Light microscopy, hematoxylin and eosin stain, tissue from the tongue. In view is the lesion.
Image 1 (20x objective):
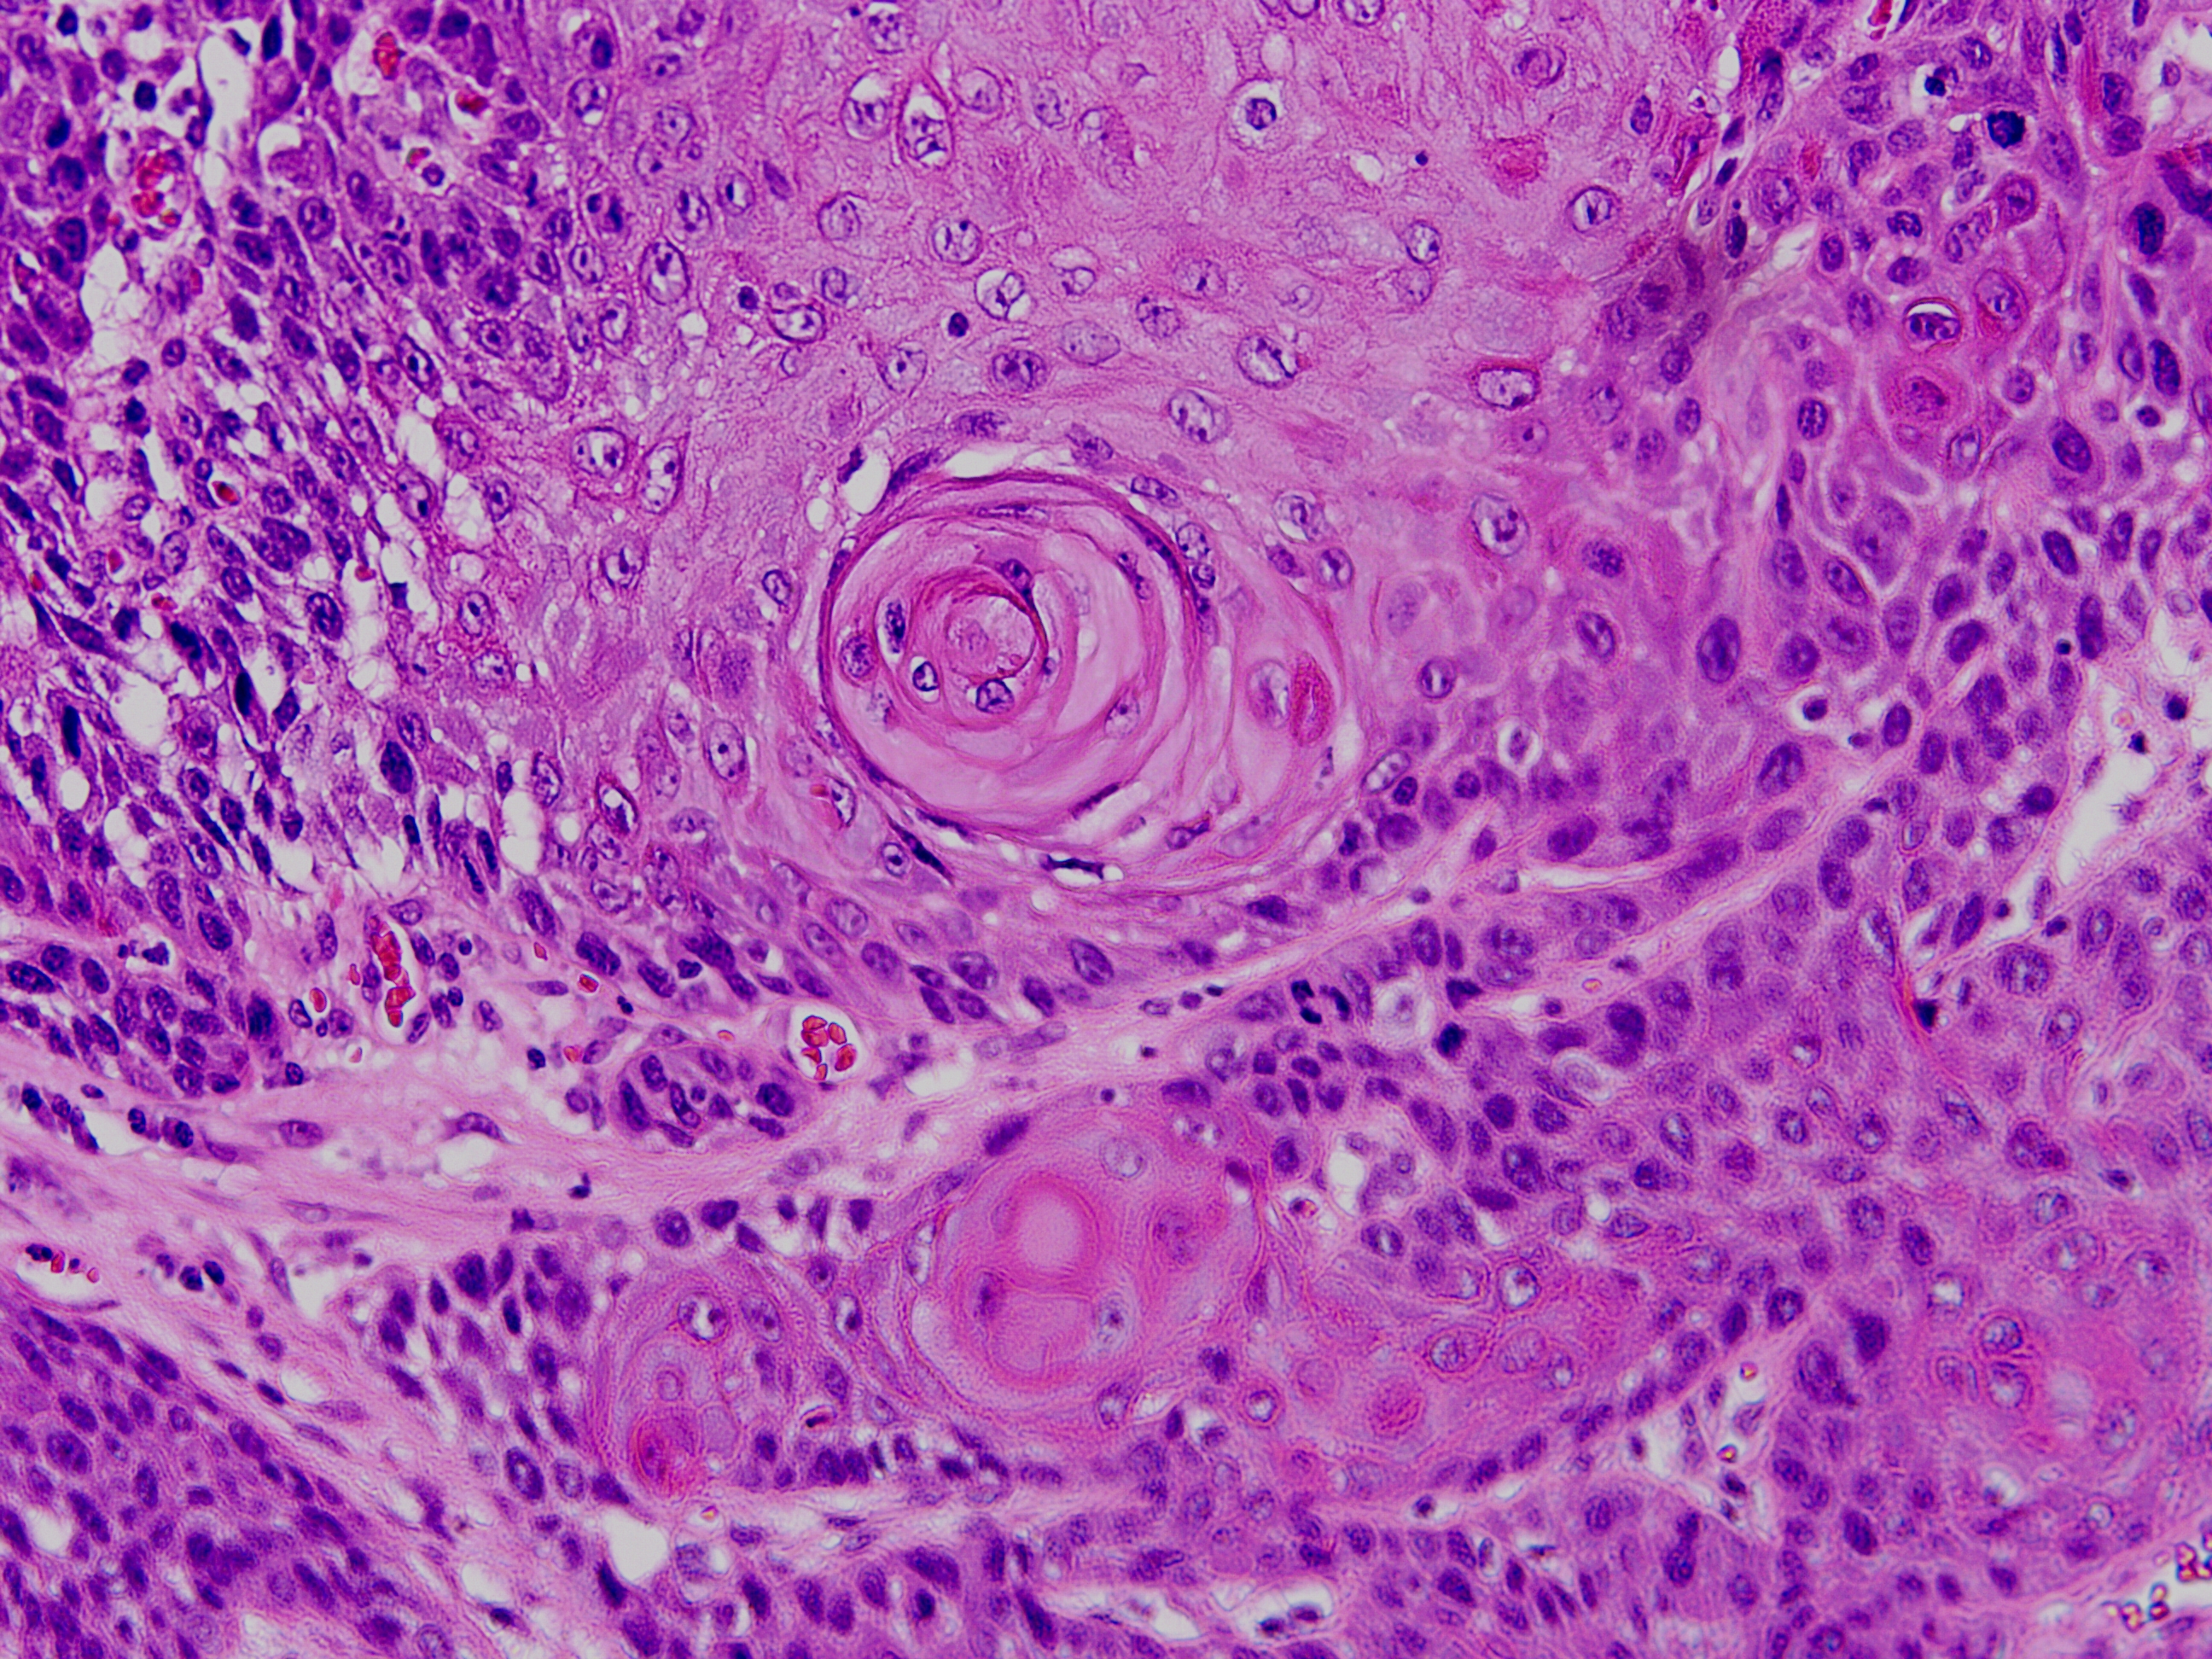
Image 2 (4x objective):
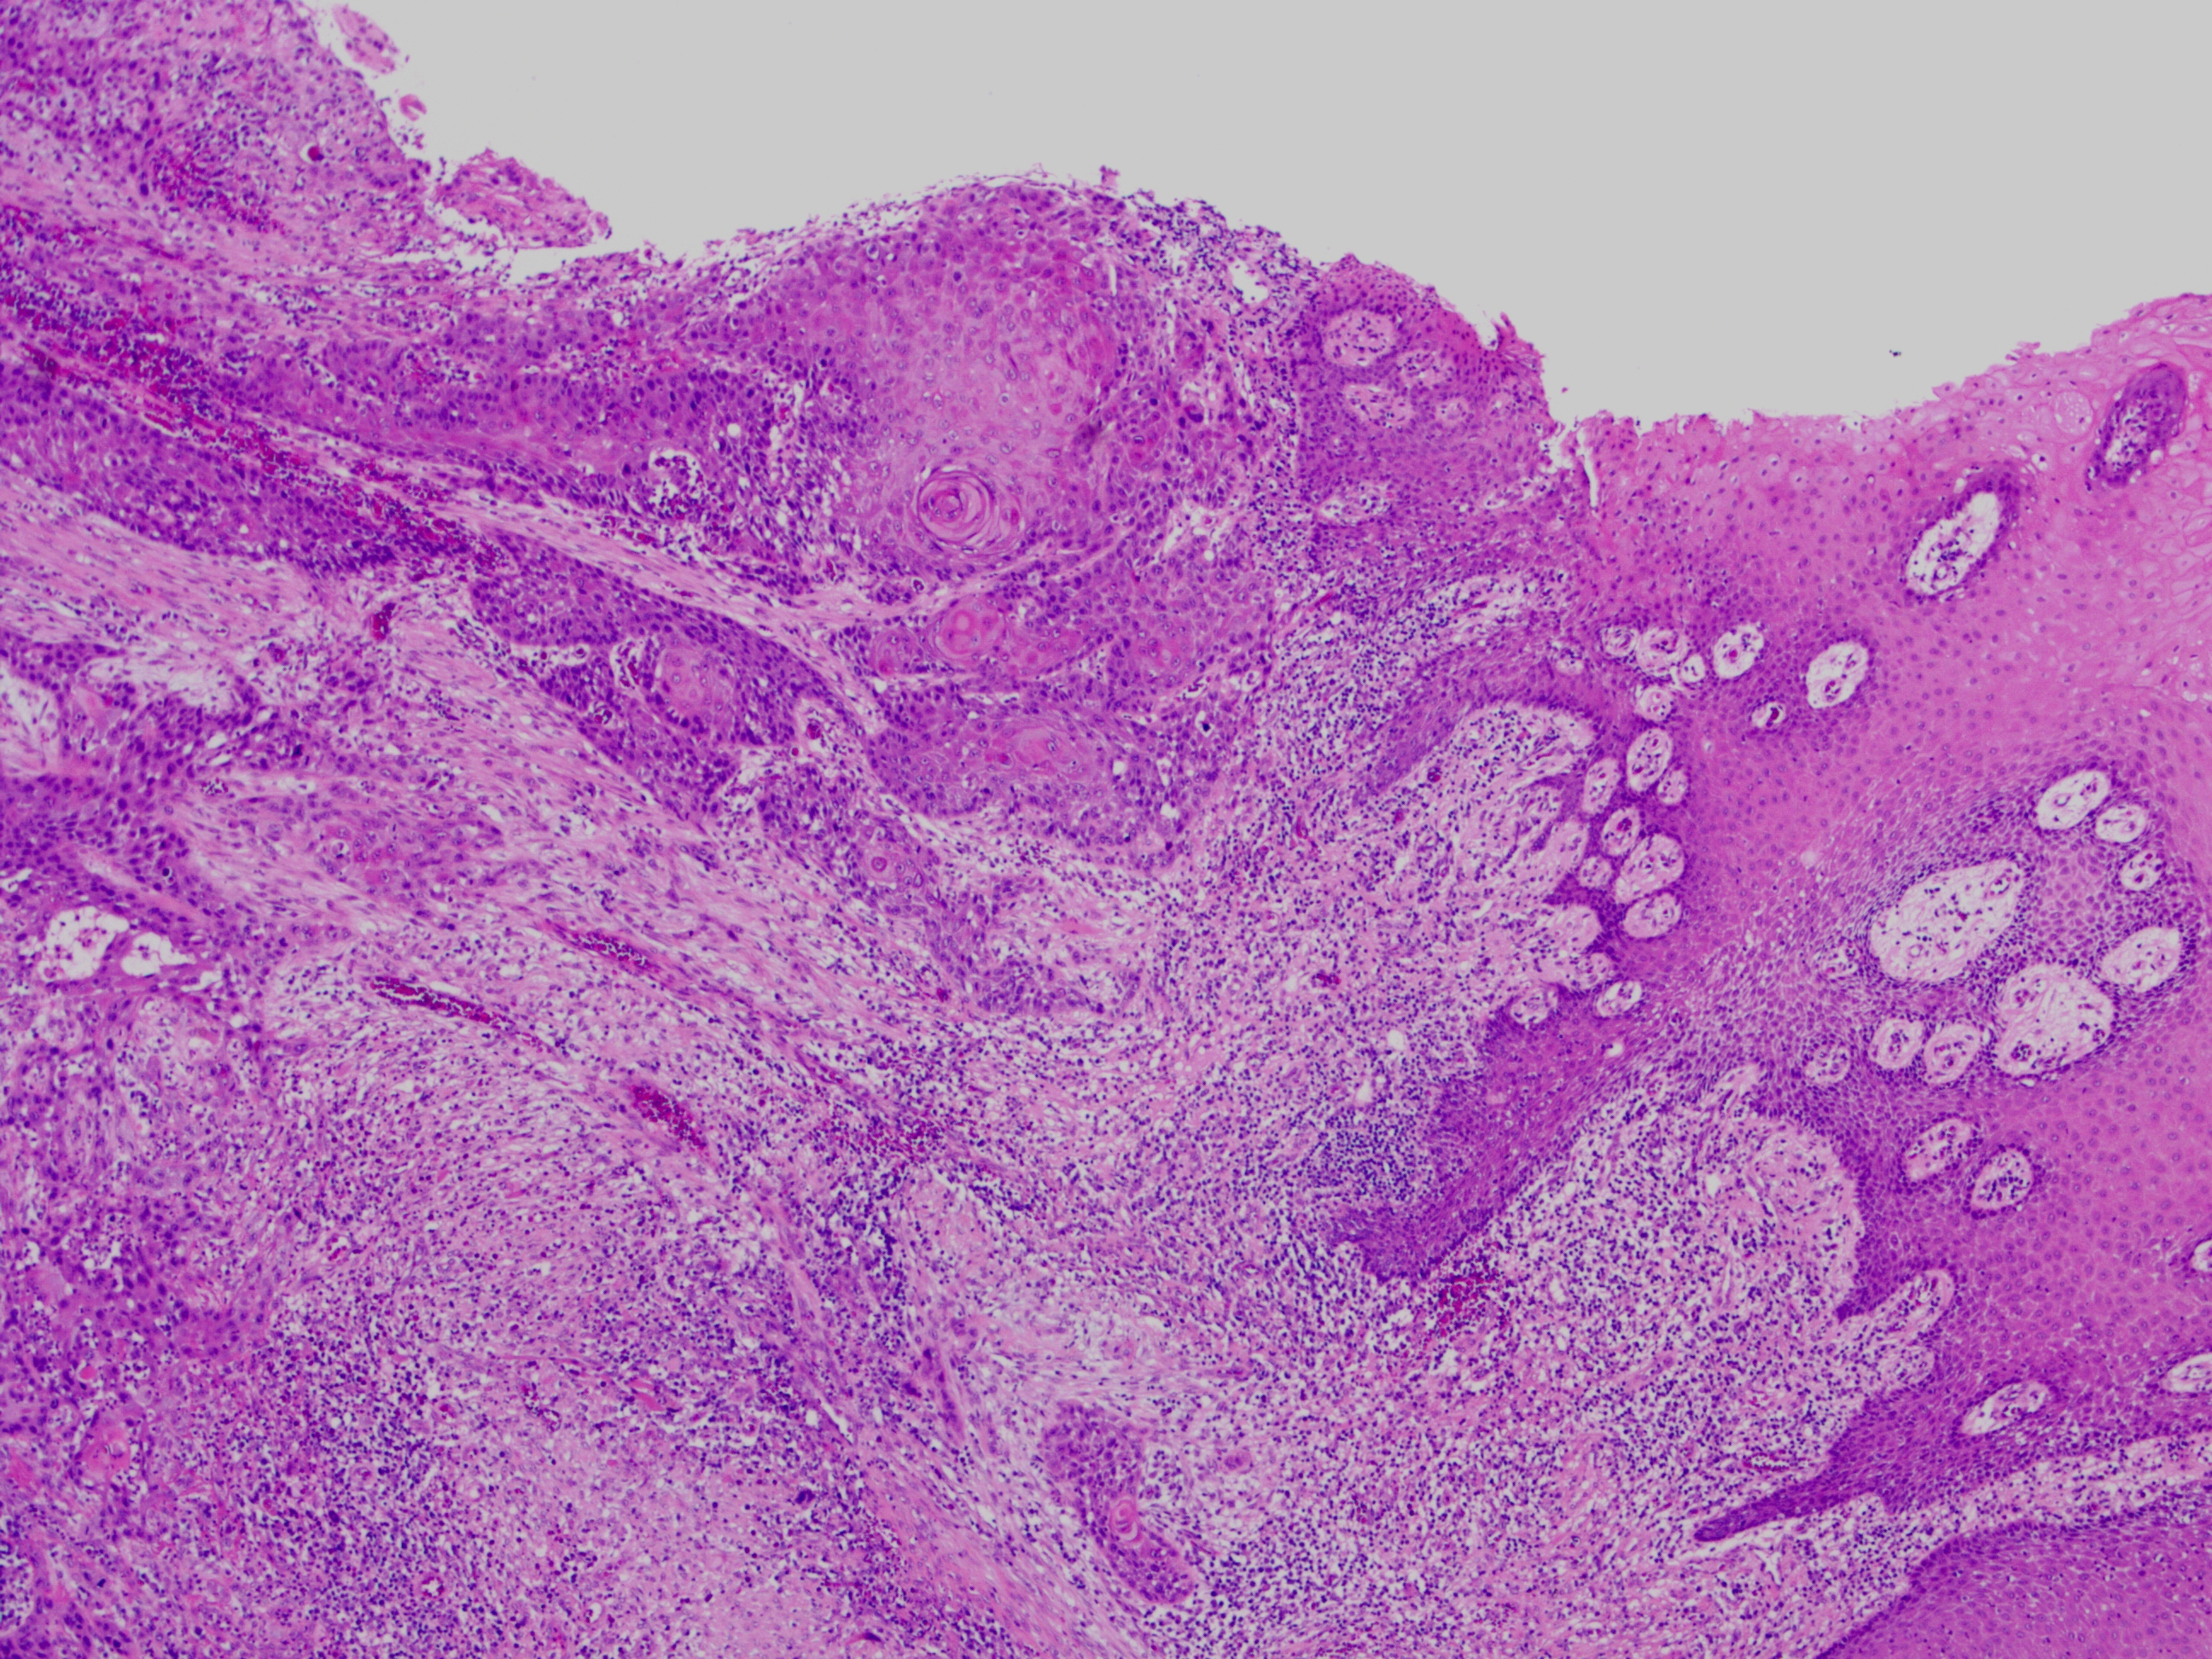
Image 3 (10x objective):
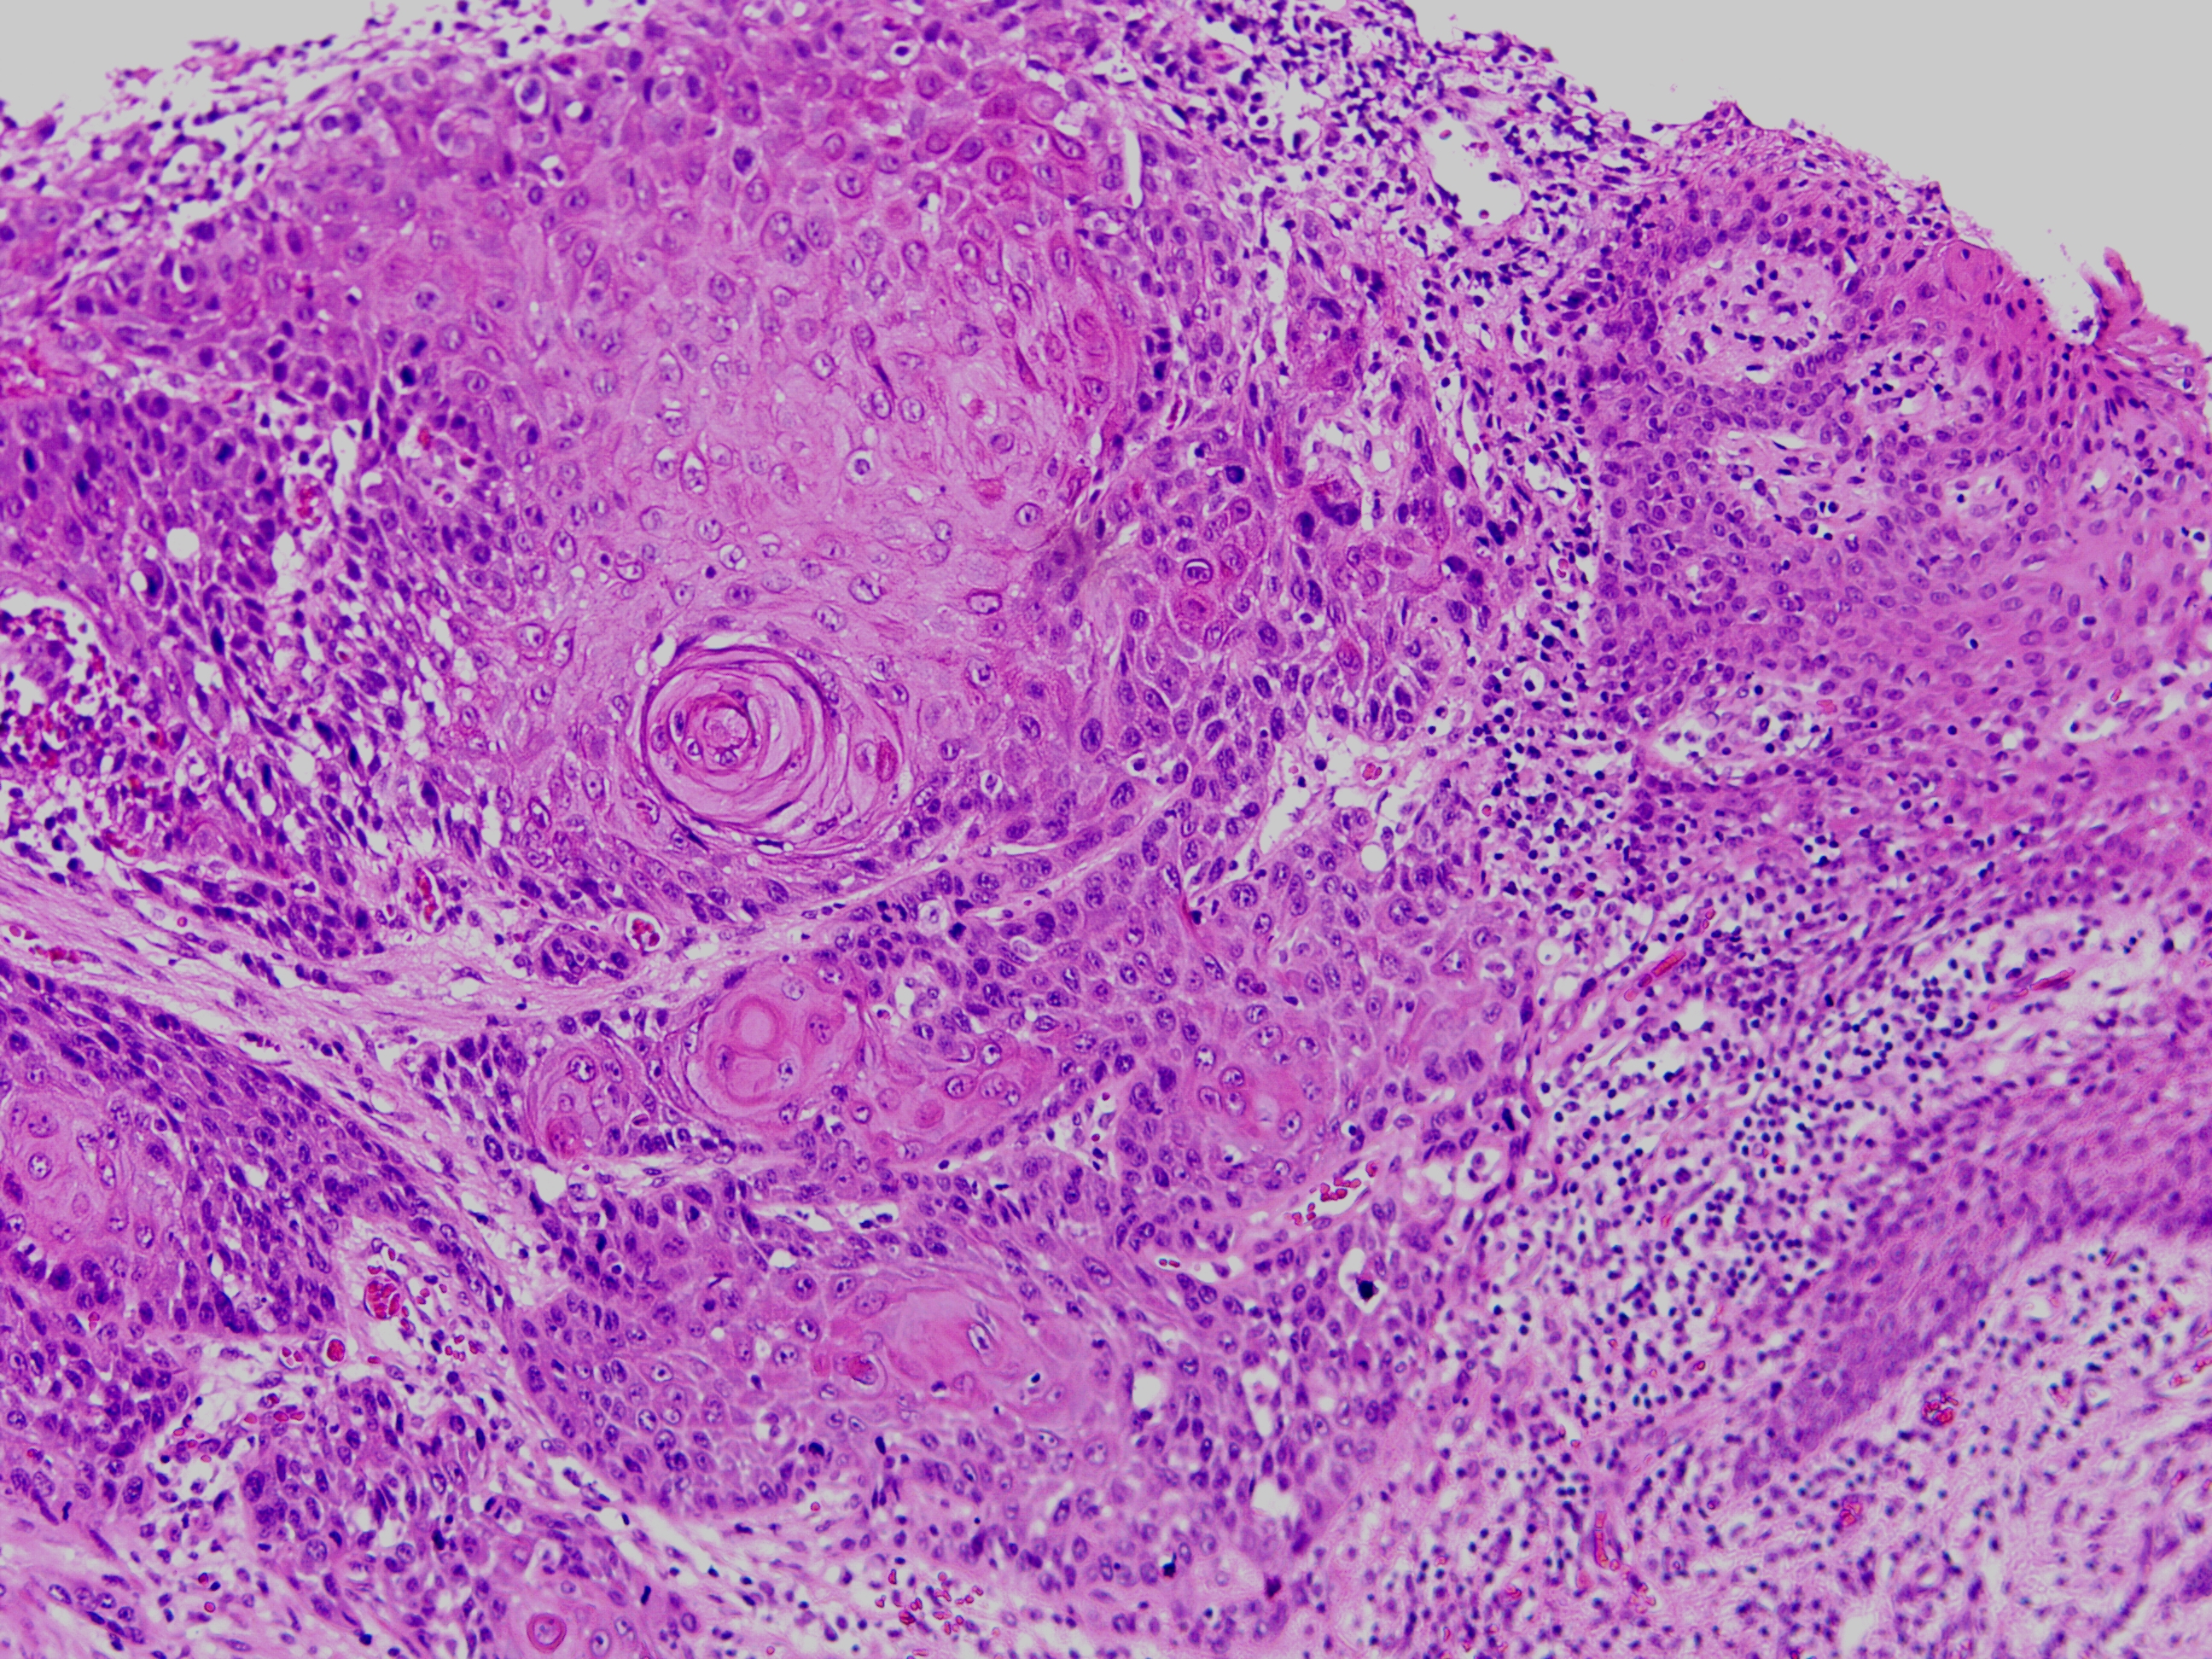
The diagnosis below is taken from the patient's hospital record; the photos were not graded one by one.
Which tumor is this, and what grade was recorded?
Oral squamous cell carcinoma, moderately differentiated.